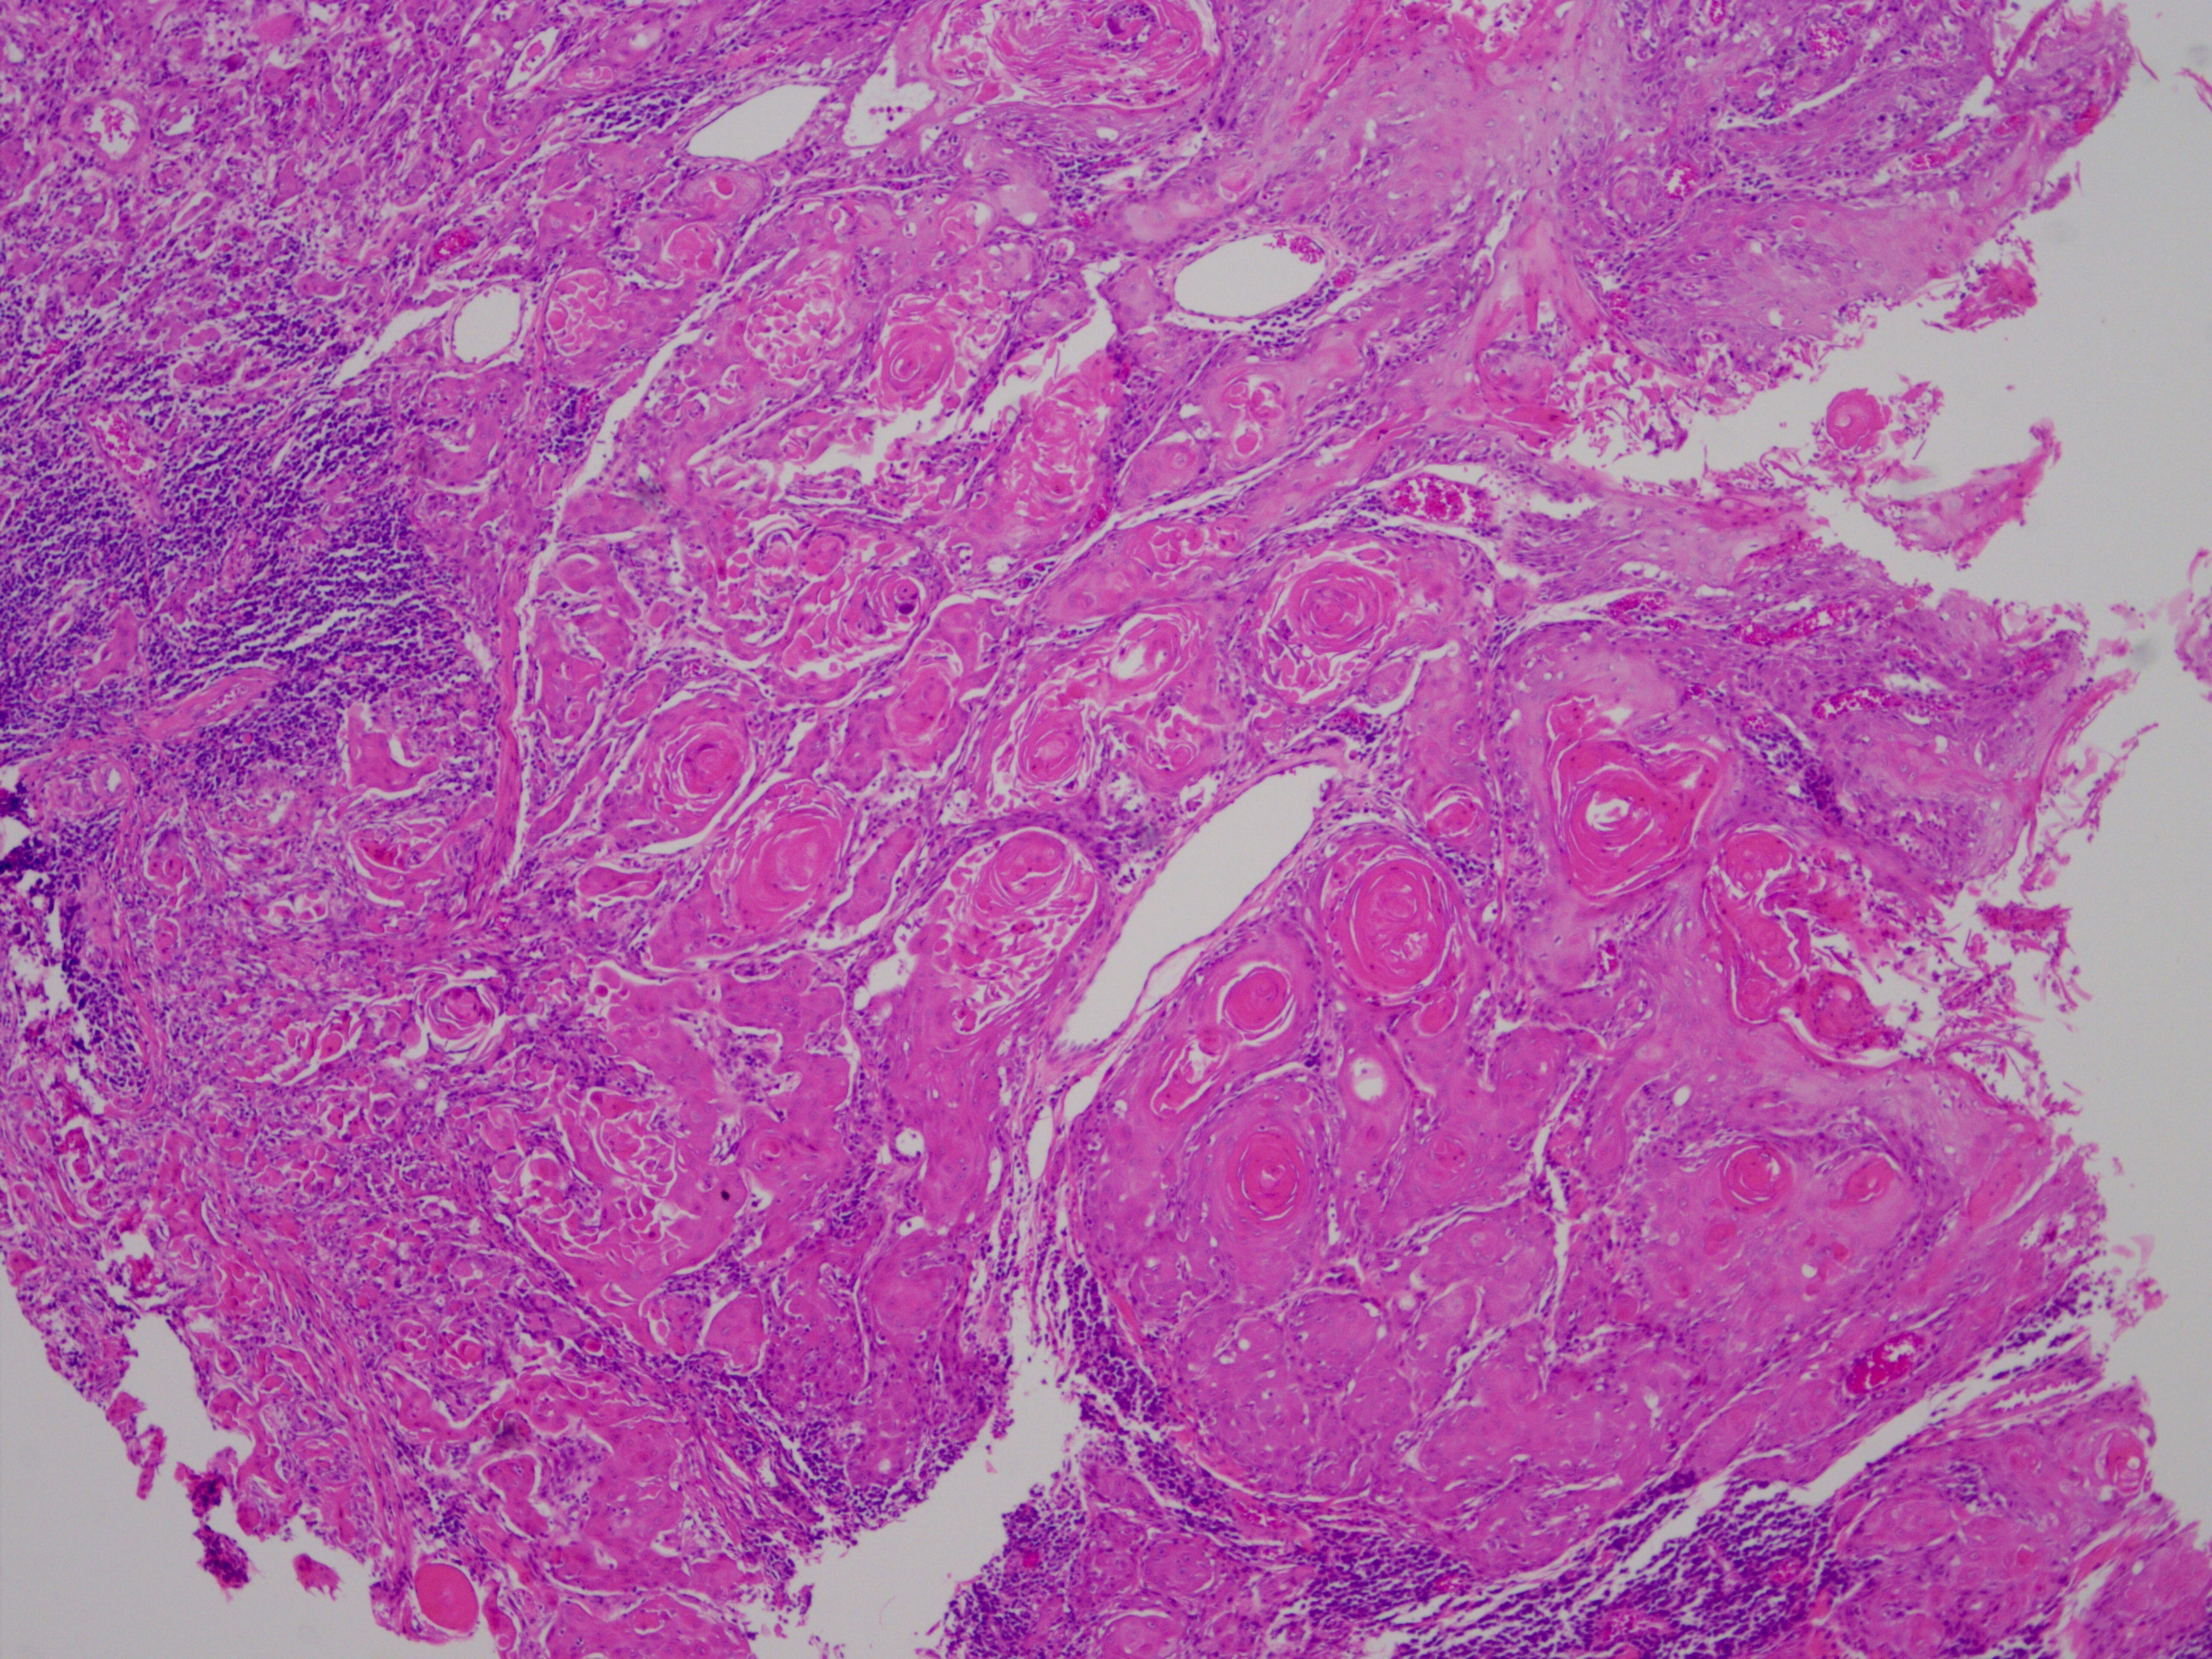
(H&E, original magnification x40)
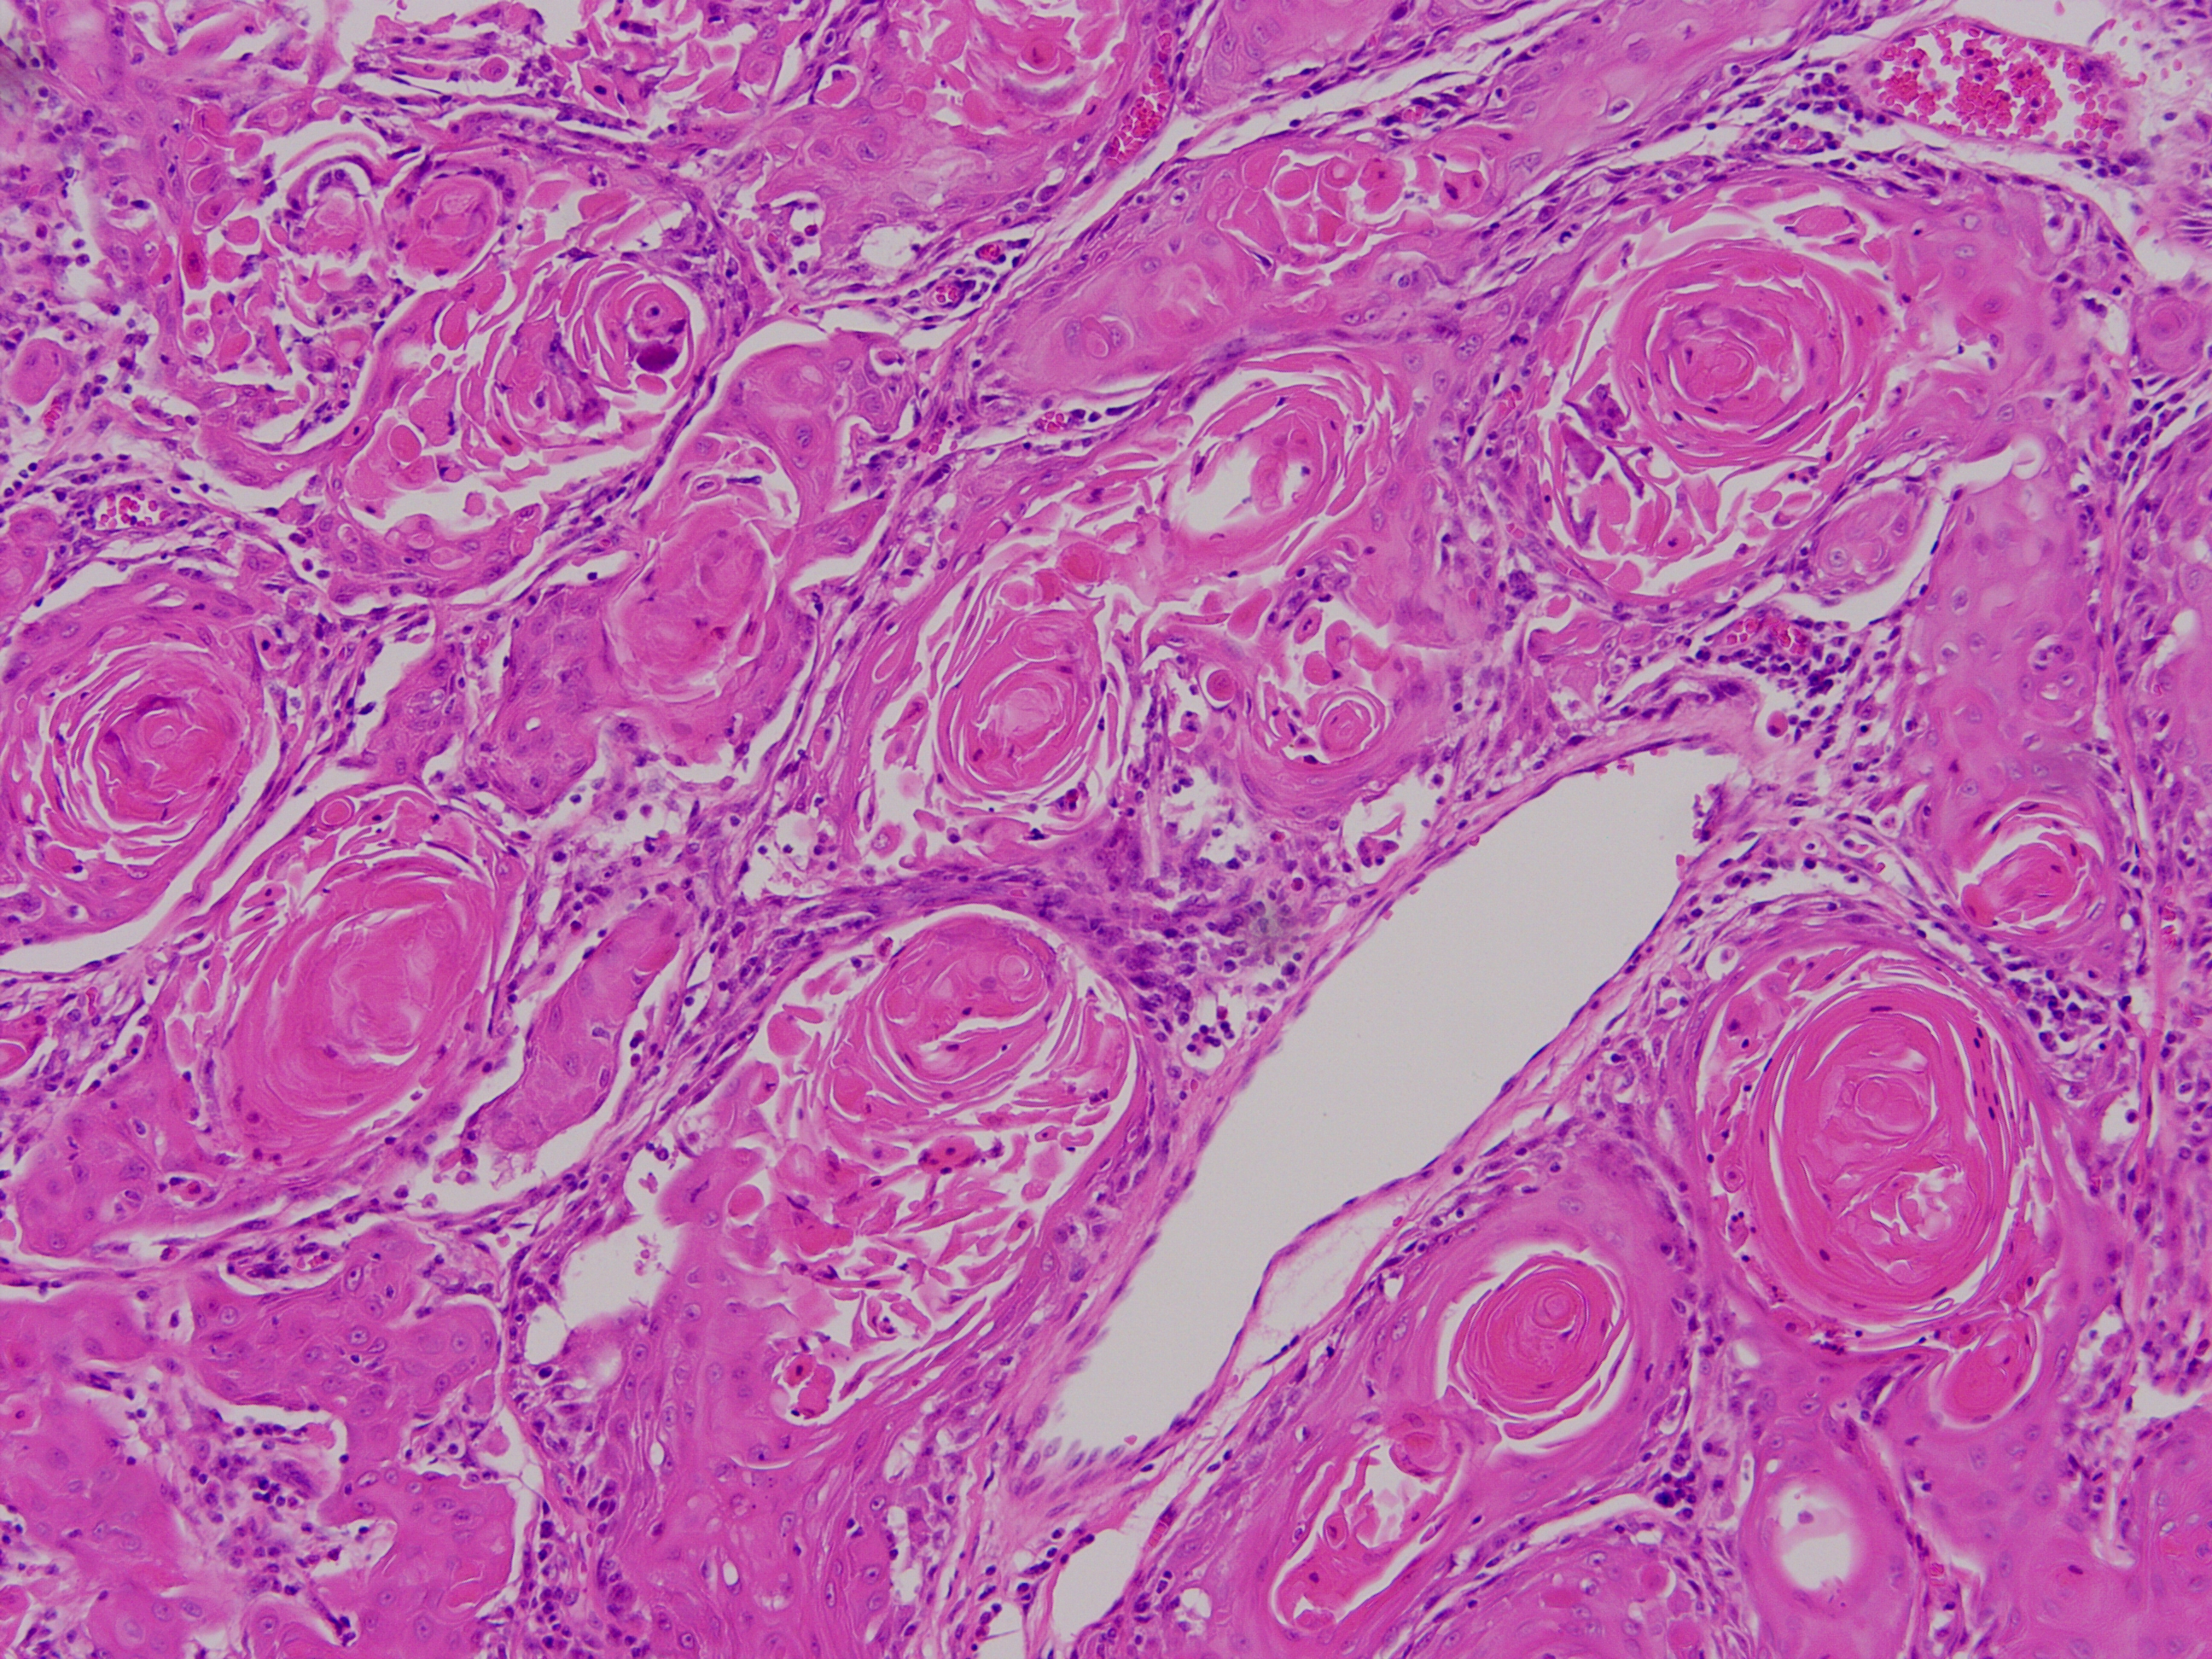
(H&E, original magnification x100)
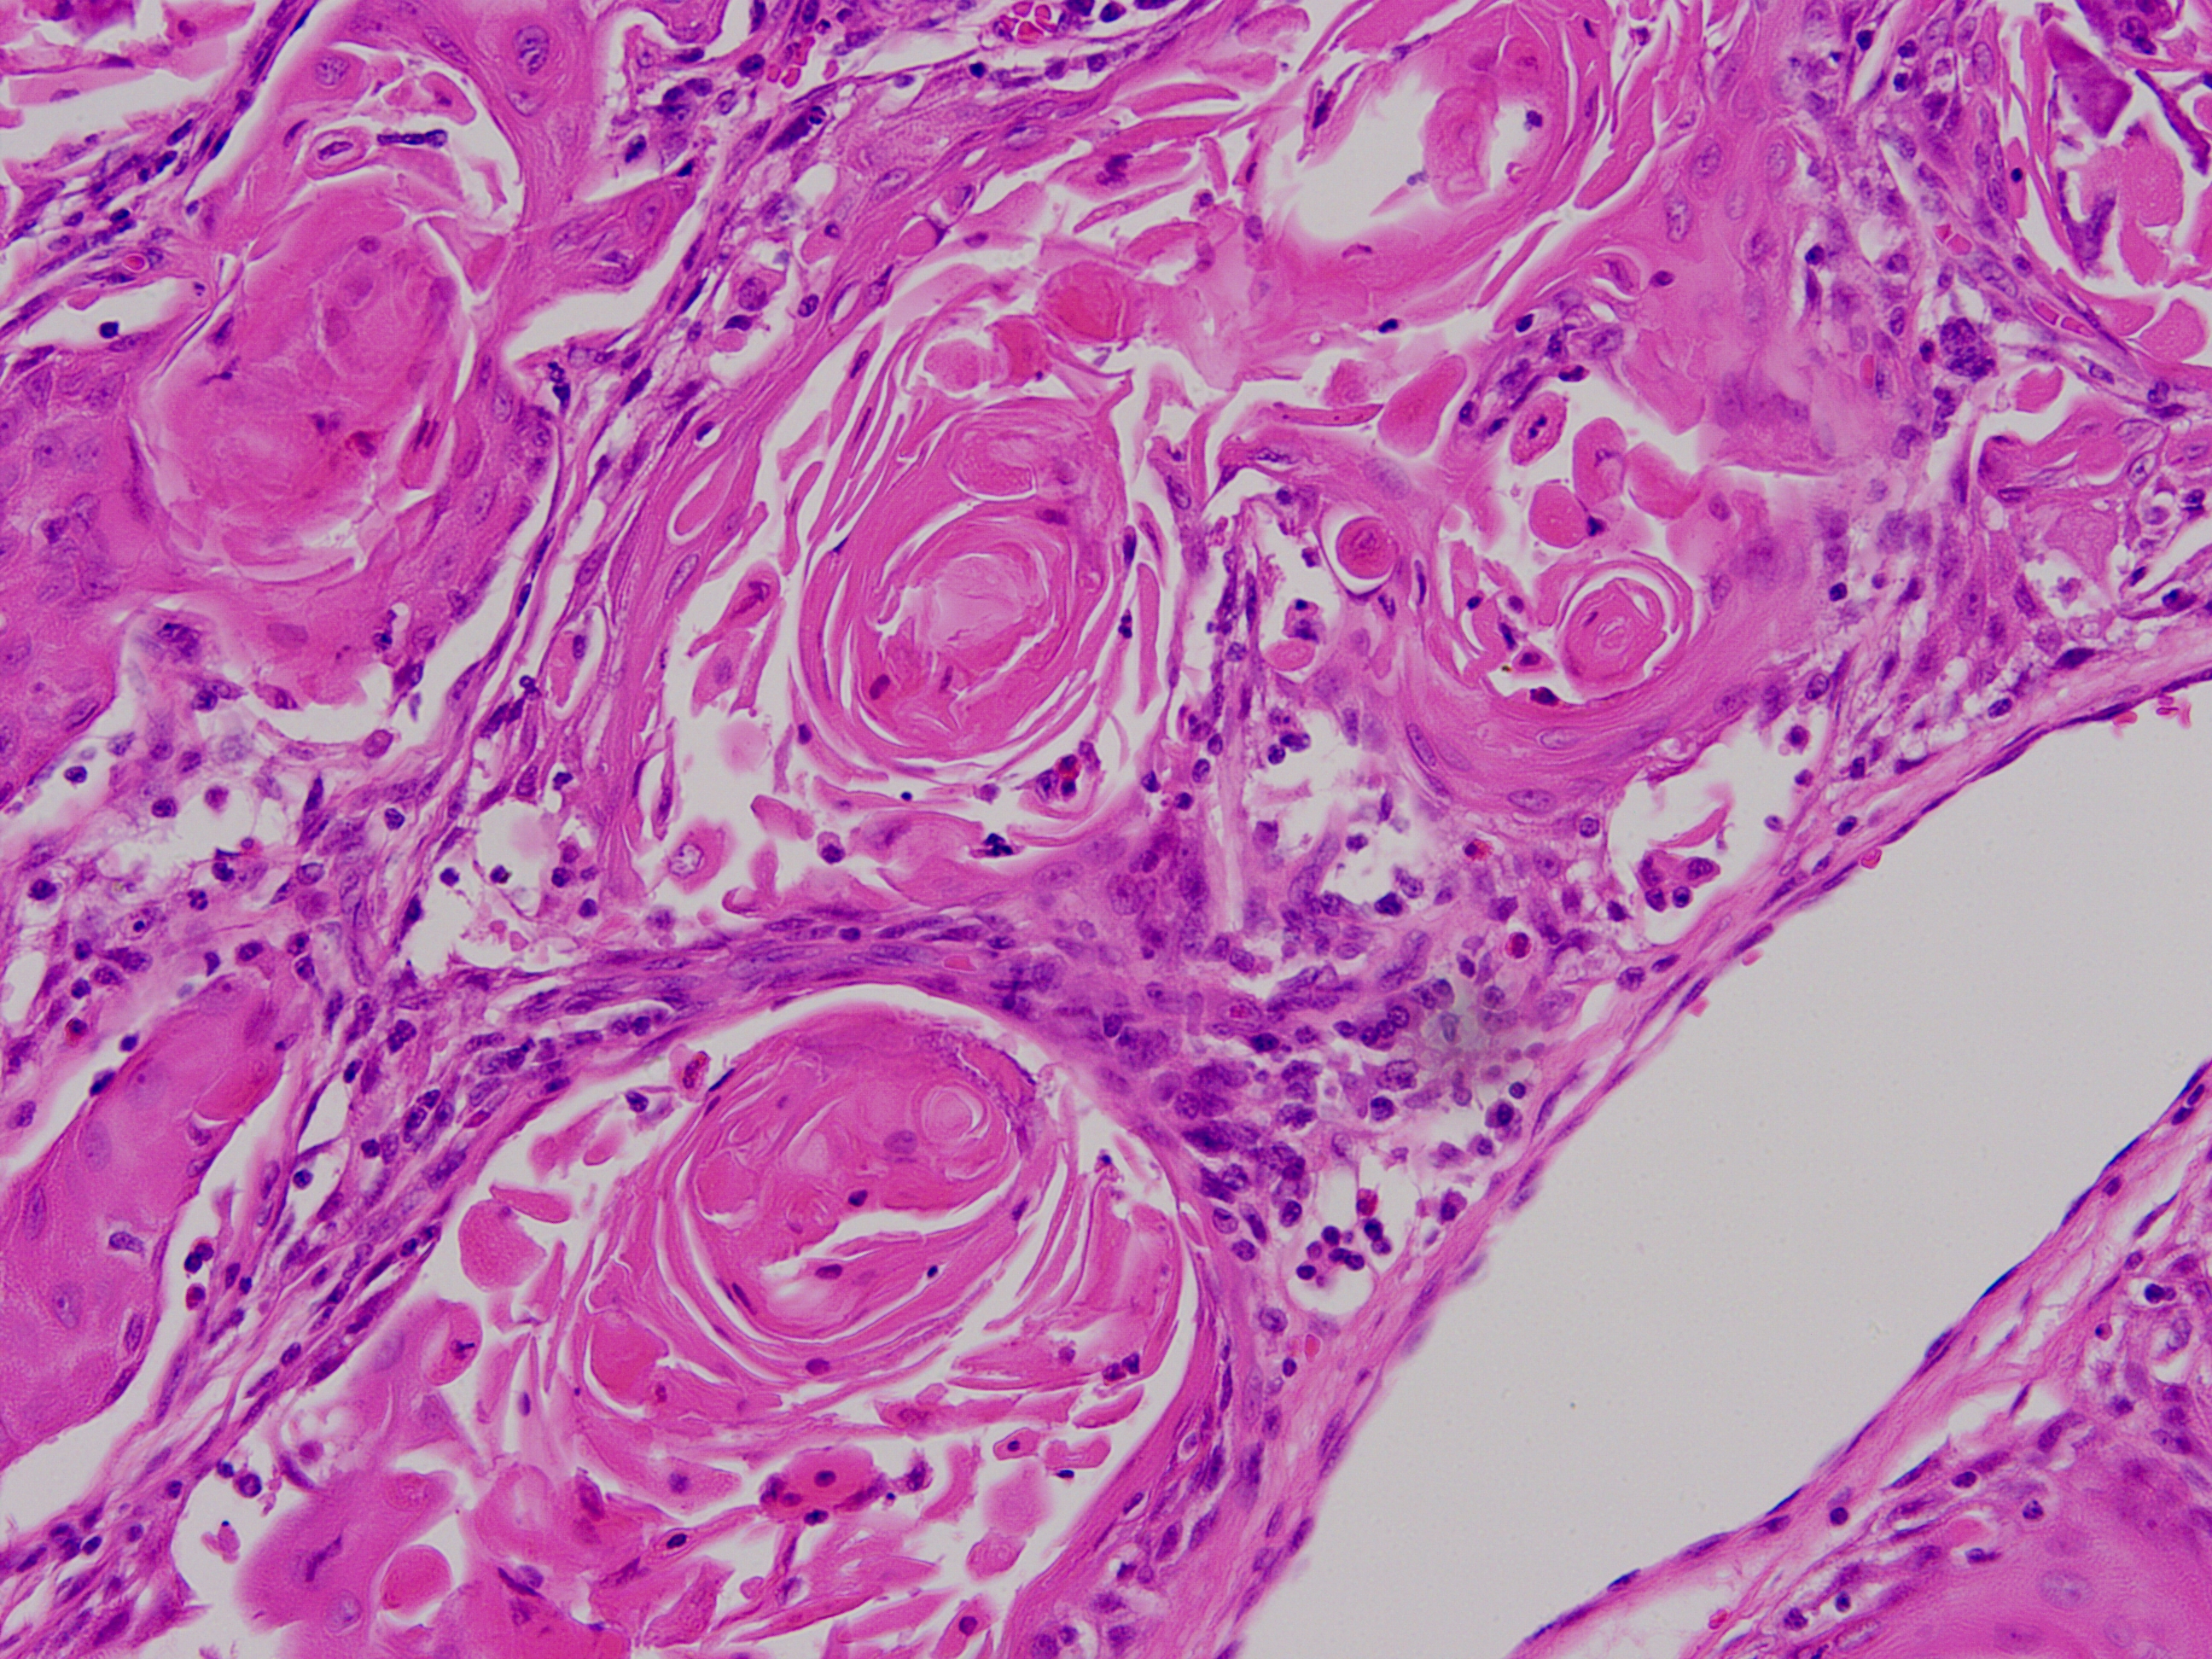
(H&E, original magnification x200)
Light microscopy, hematoxylin and eosin stain, tissue from the gingiva or jaw. In view is the tumor core.
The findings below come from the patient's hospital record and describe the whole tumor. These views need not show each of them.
Diagnosis: squamous cell carcinoma
Histologic grade: well differentiated
Vascular invasion: none recorded
Perineural invasion: none recorded
Regional lymph node metastasis: none recorded
Surgical margin: negative